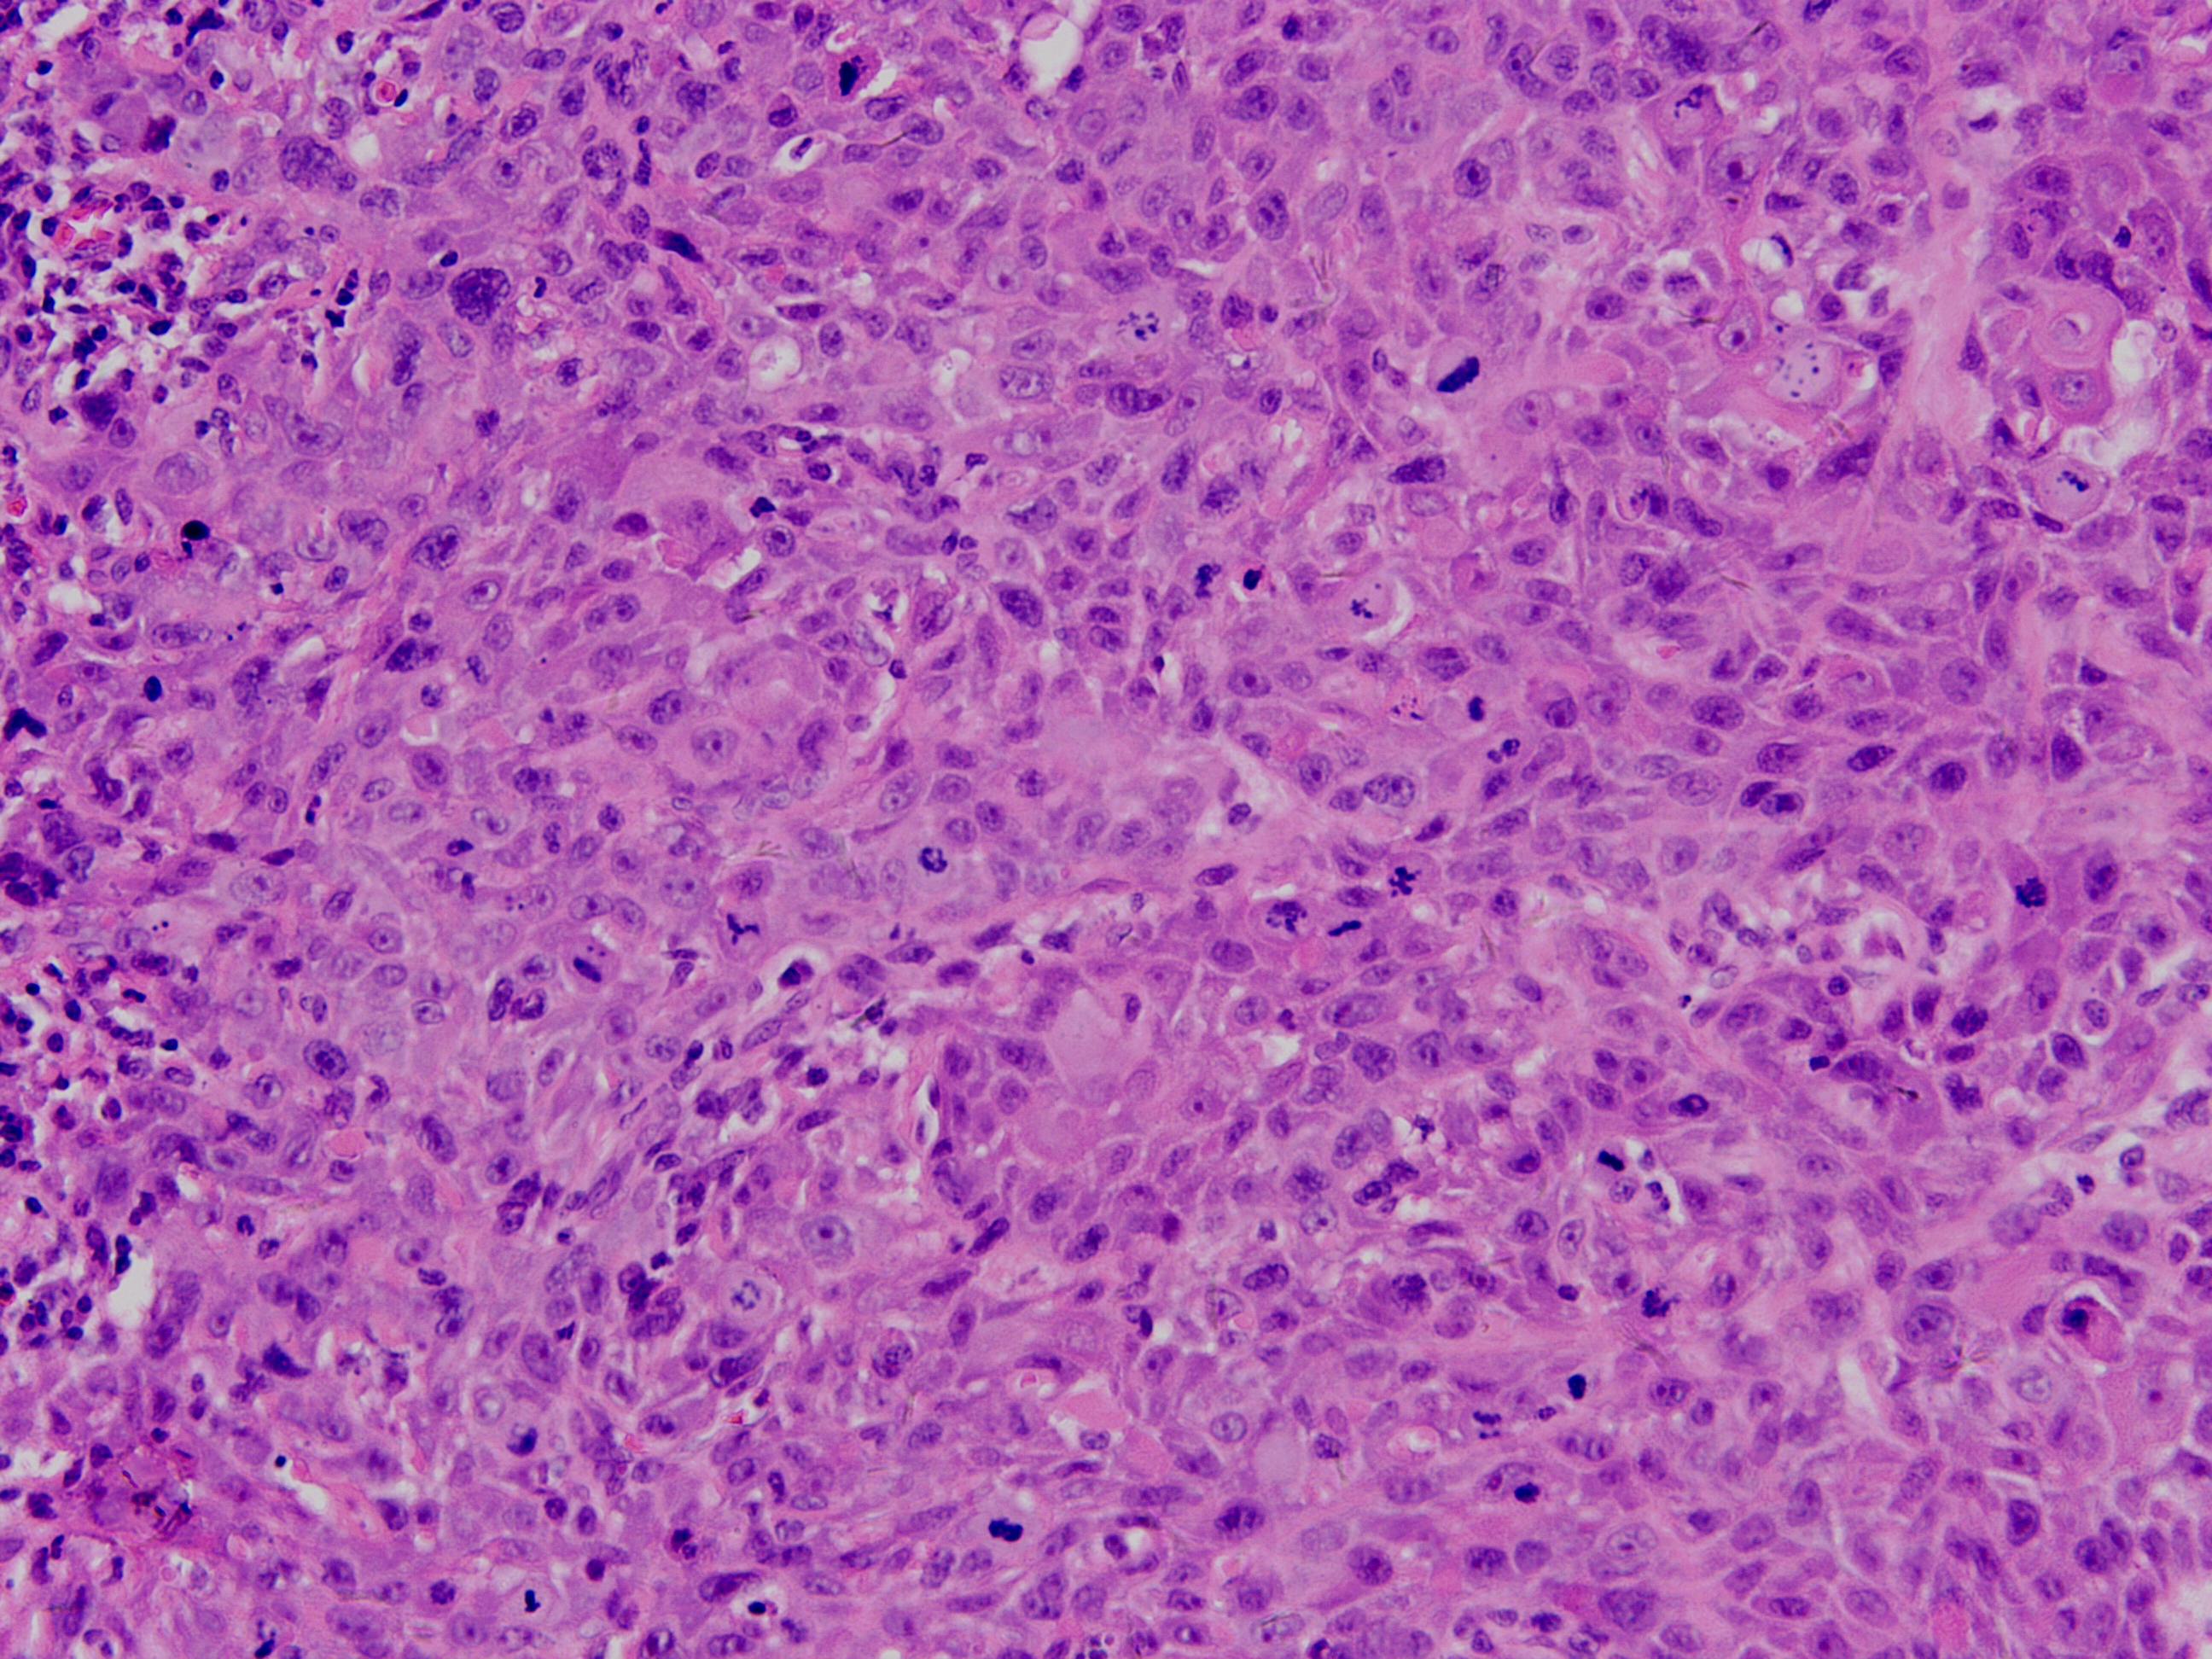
(H&E, original magnification x200)
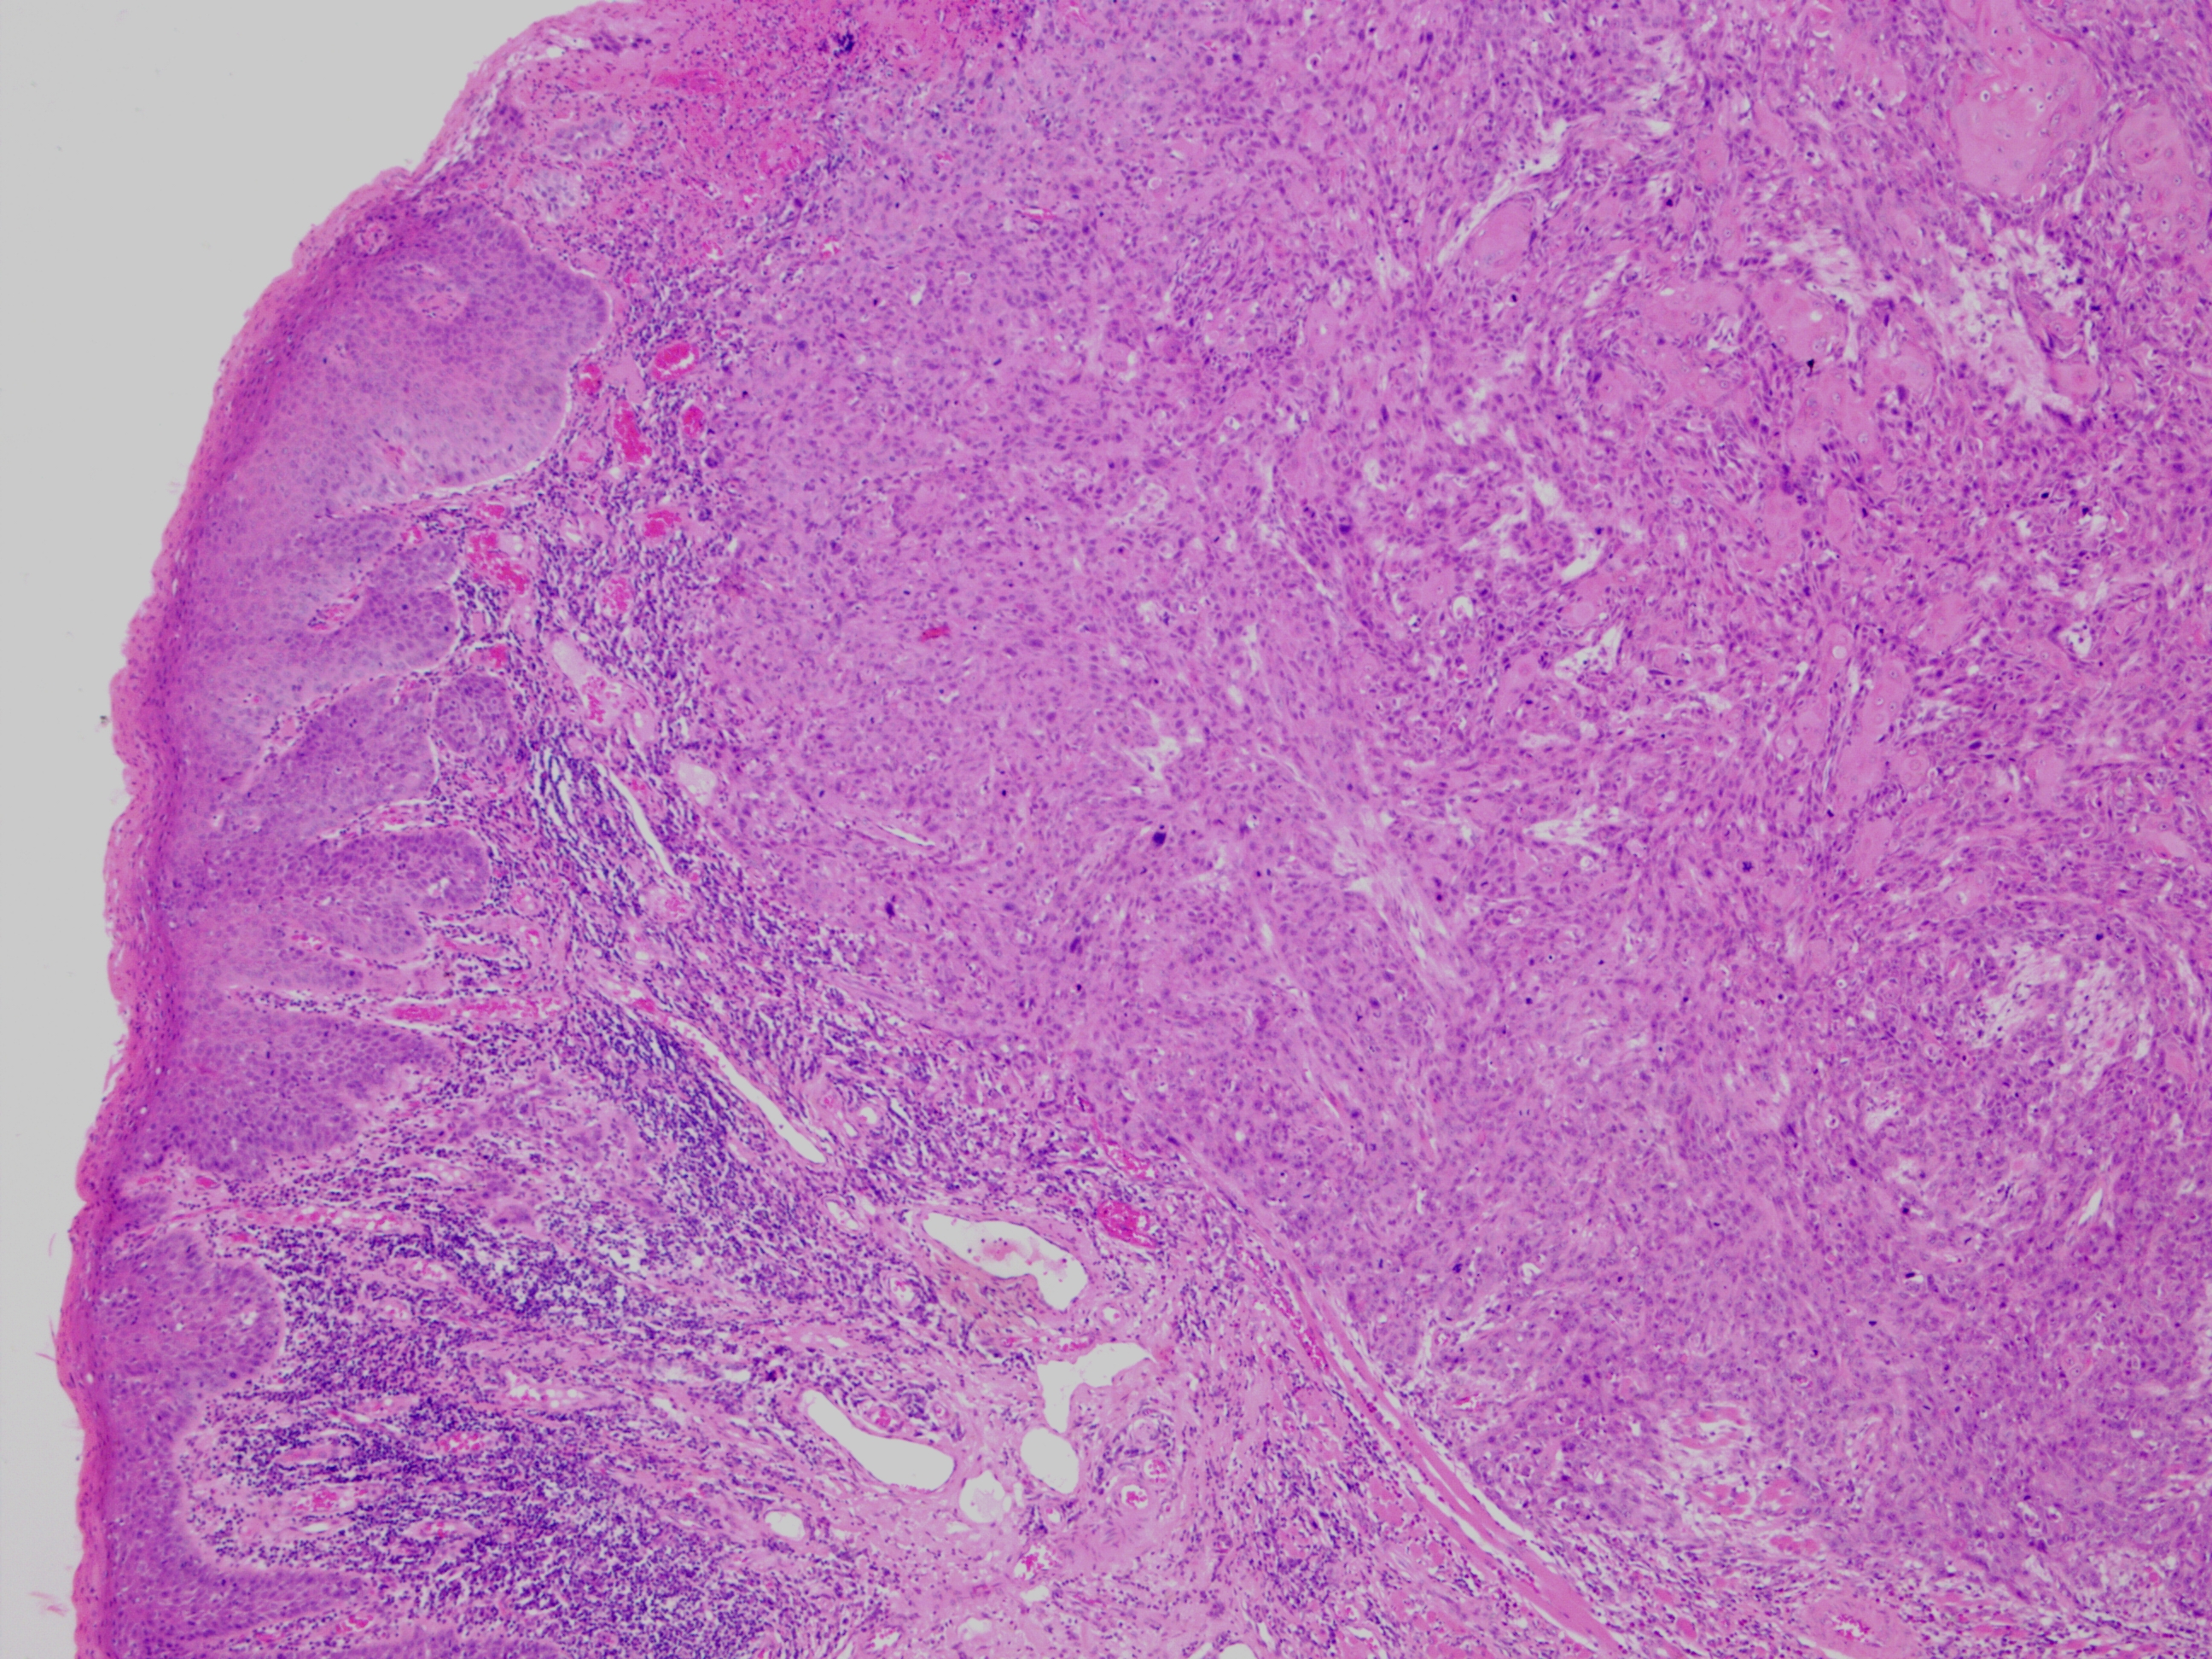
(H&E, original magnification x40)
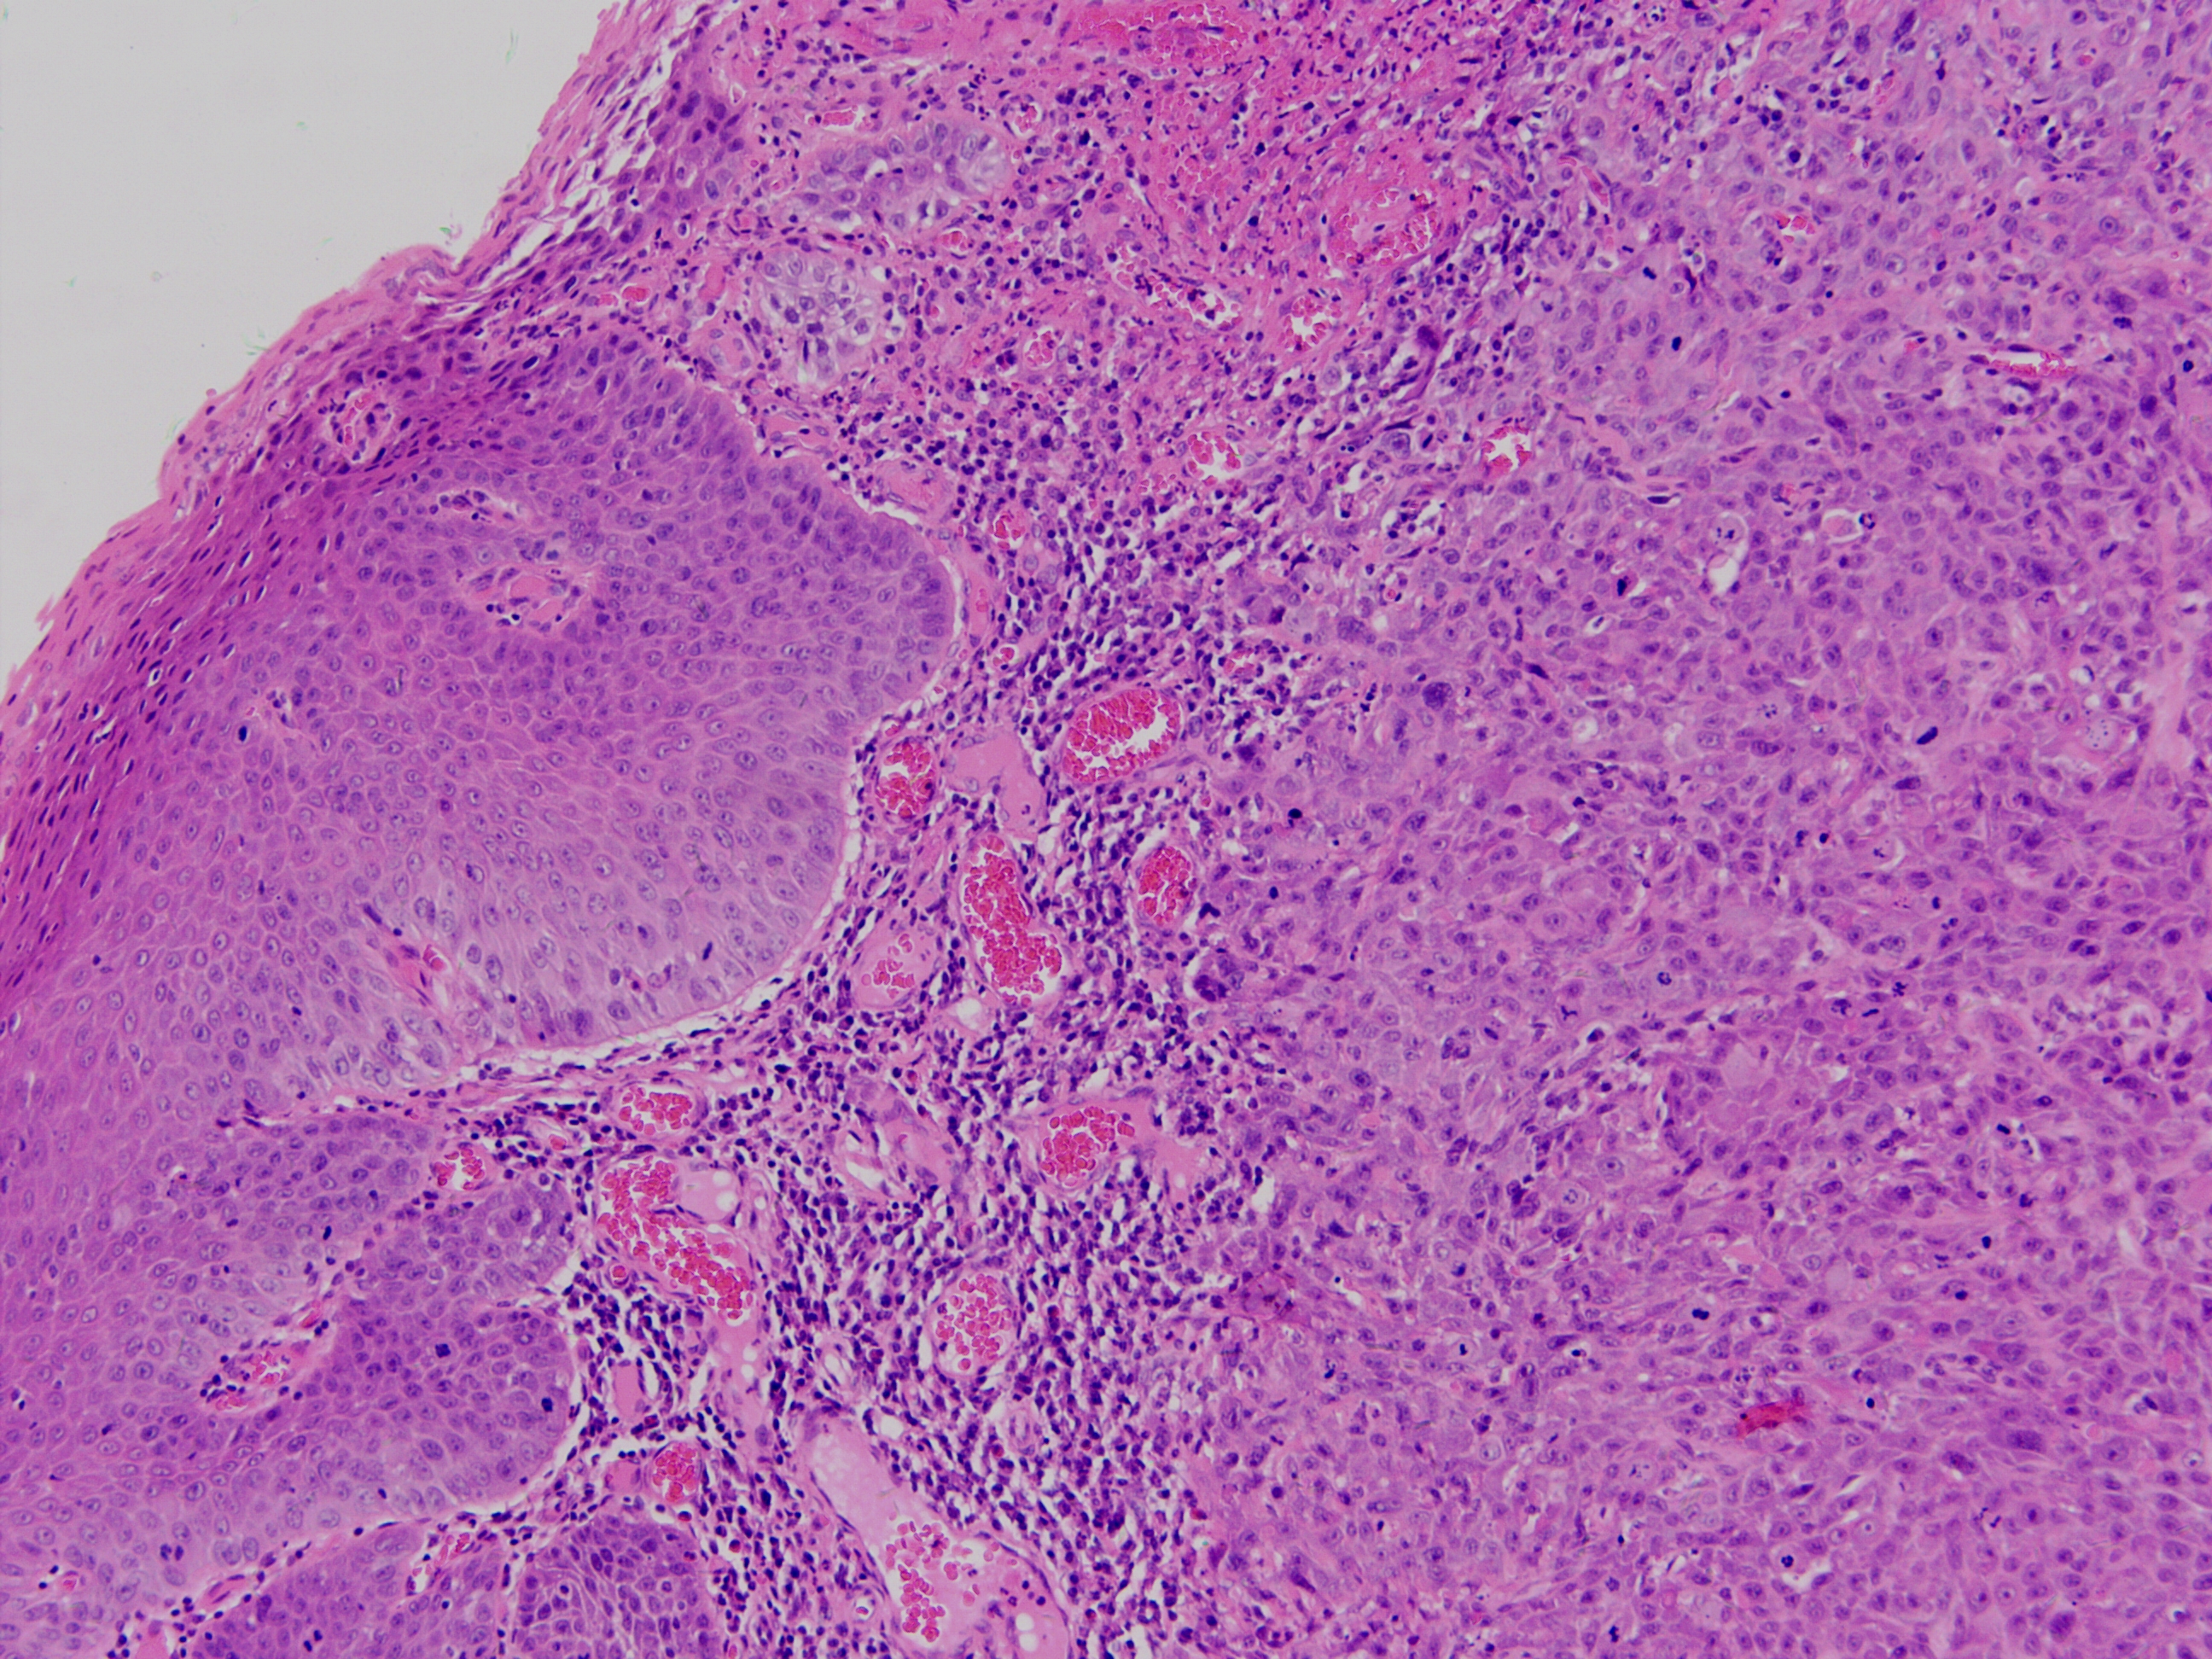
(H&E, original magnification x100)
Light microscopy, hematoxylin and eosin stain, tissue from the tongue. In view is the tumor.
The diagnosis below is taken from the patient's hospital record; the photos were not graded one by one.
{
  "diagnosis": "oral squamous cell carcinoma",
  "differentiation": "moderately differentiated"
}